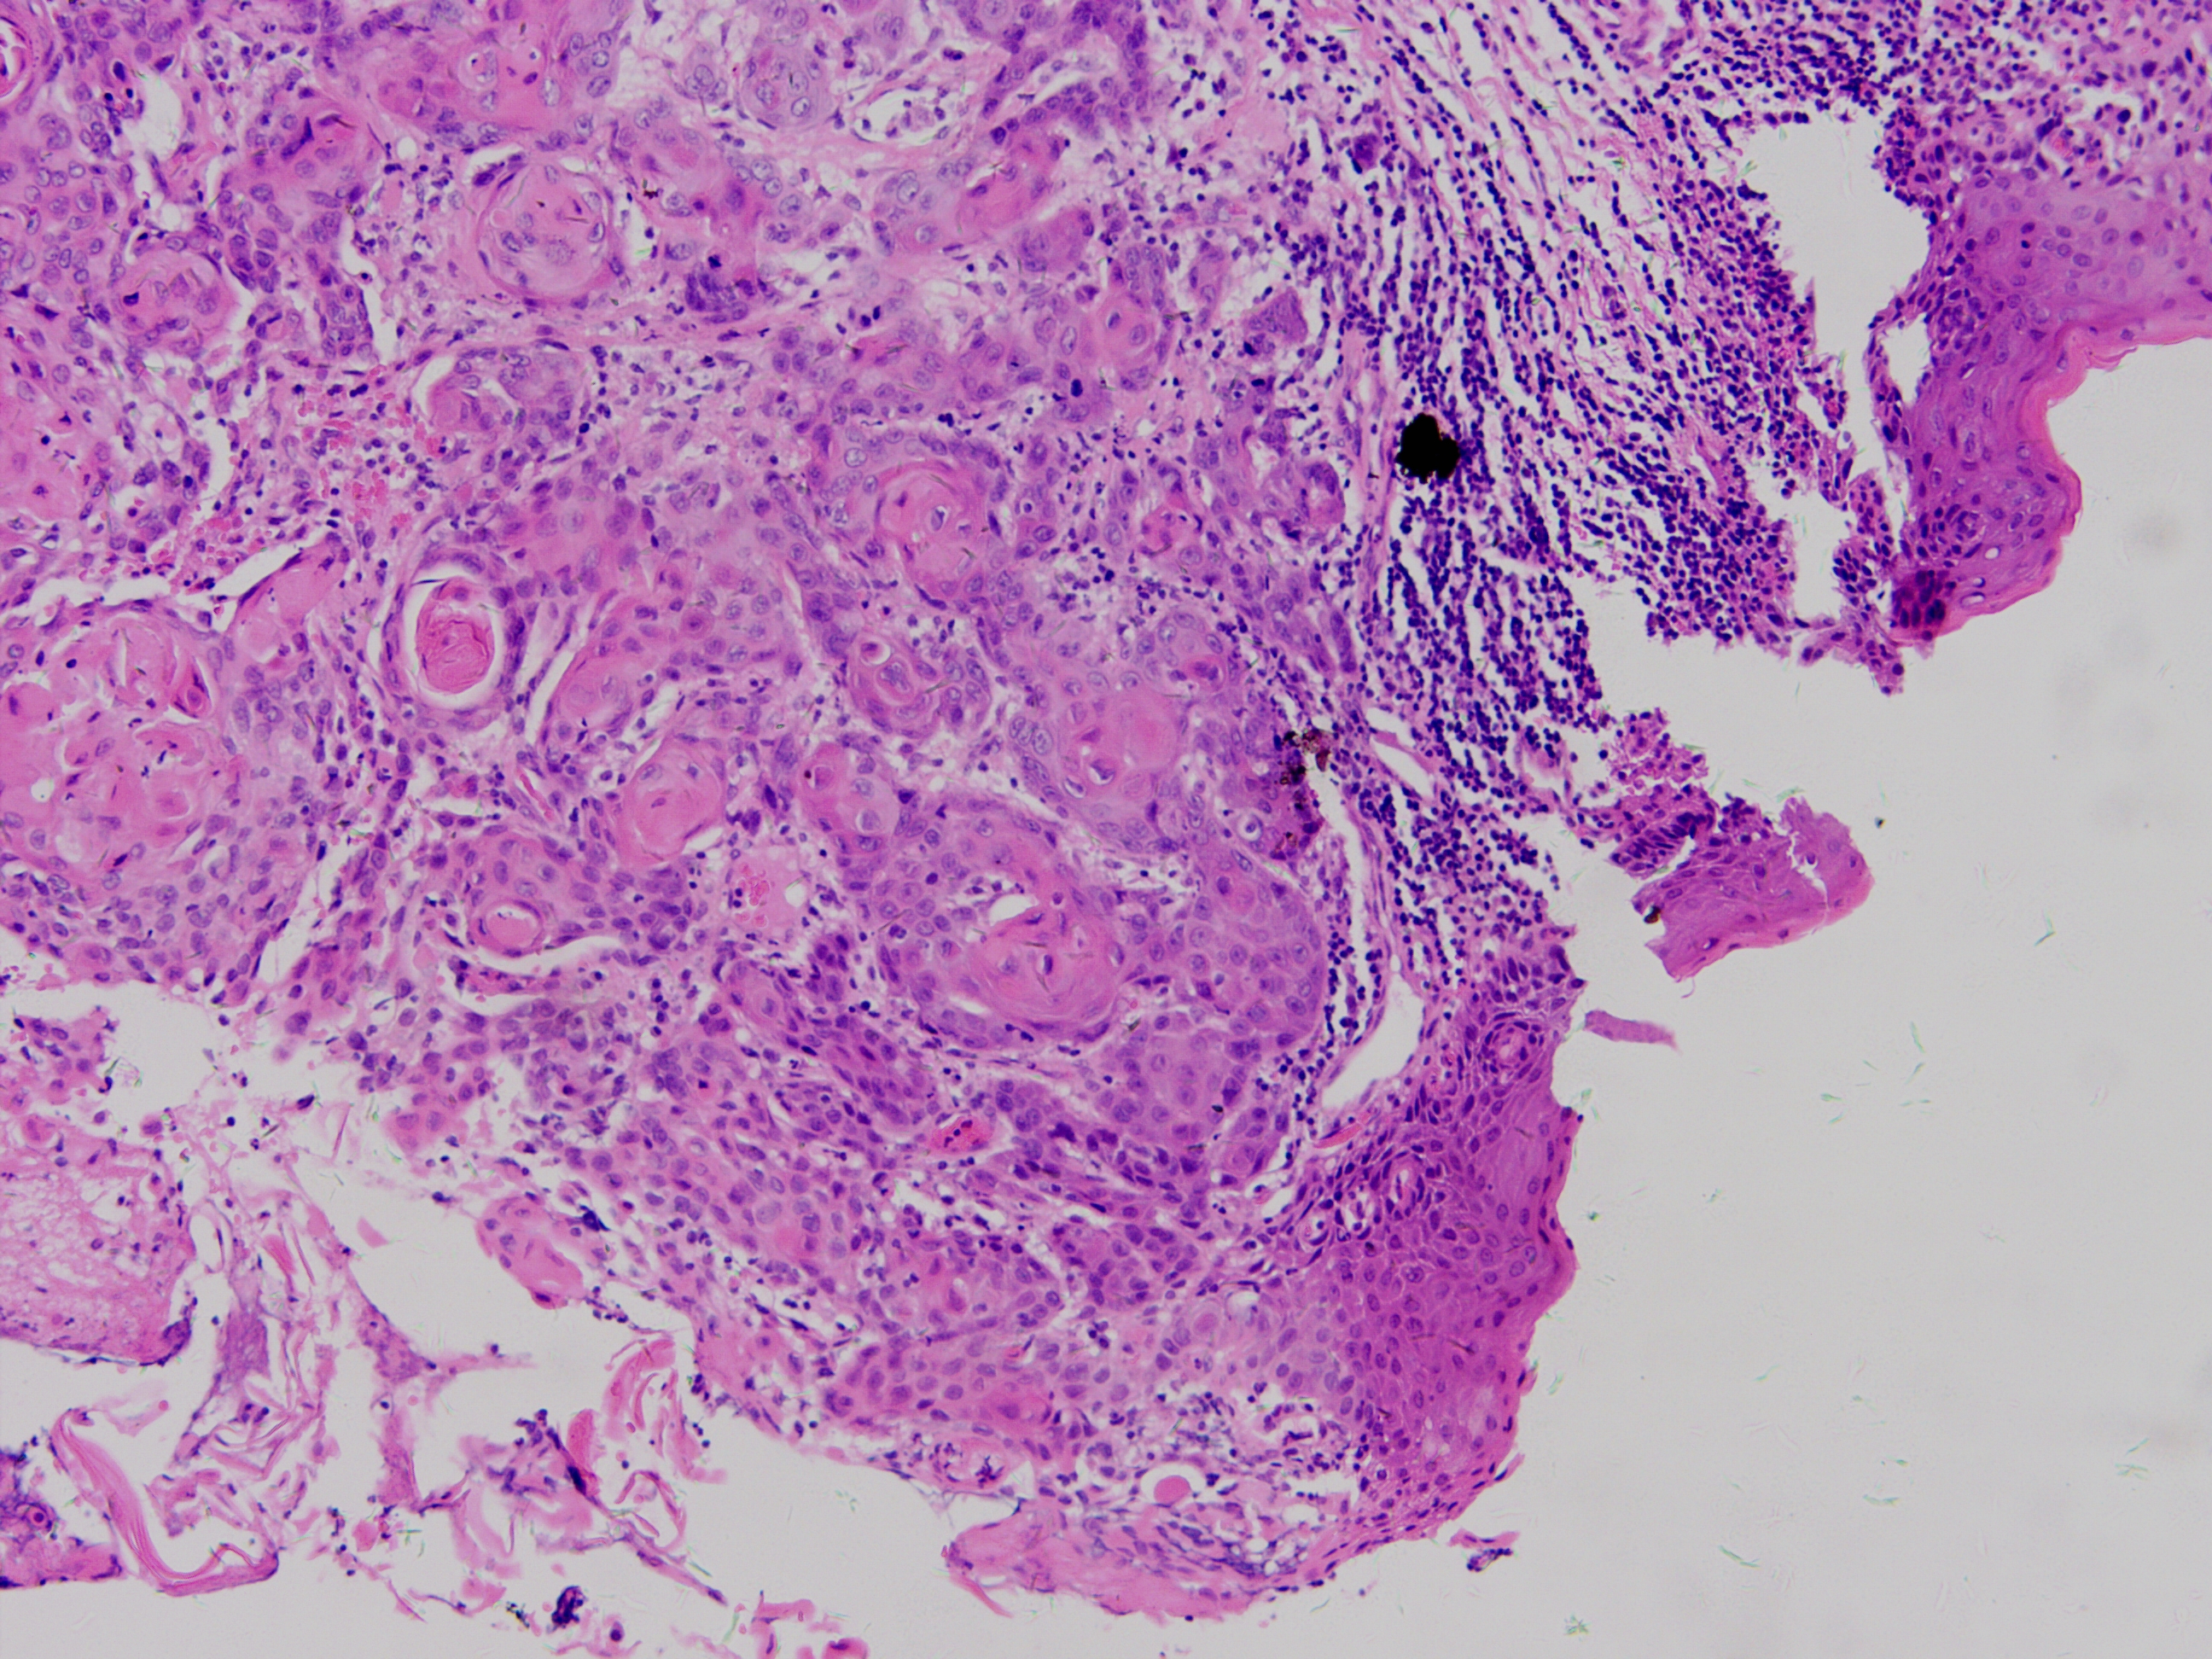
View 1: 10× objective.
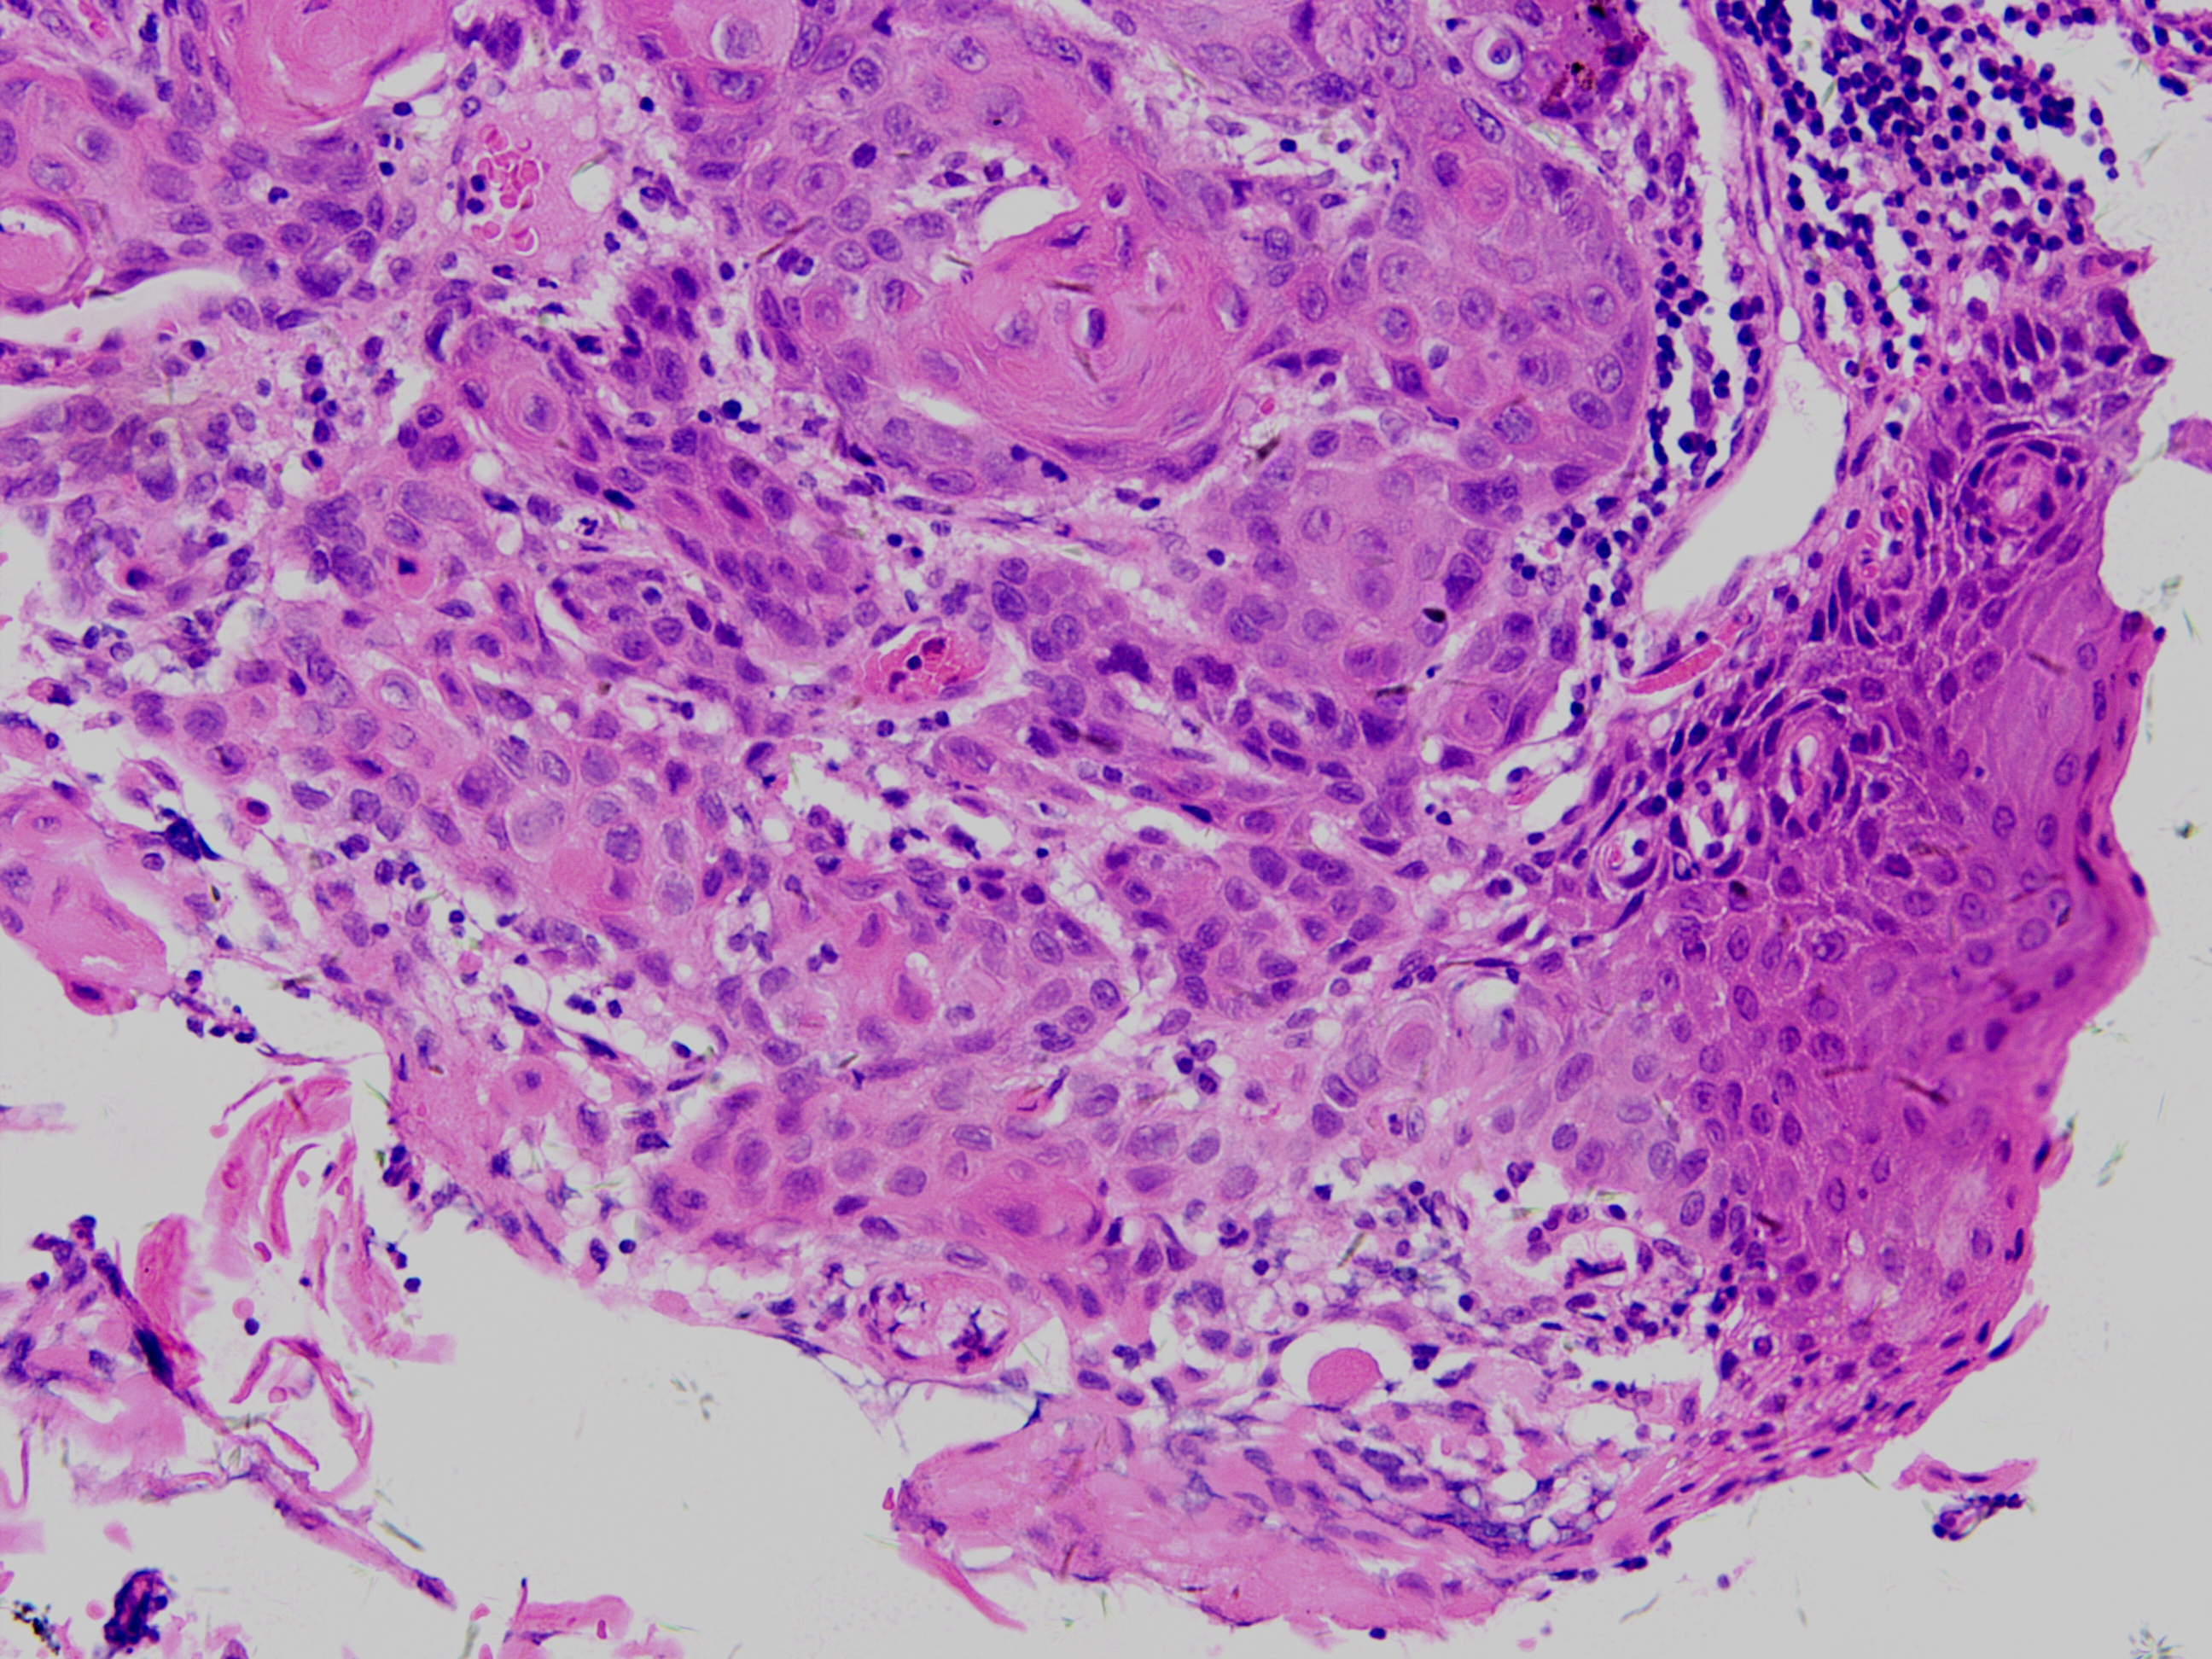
View 2: 20× objective.
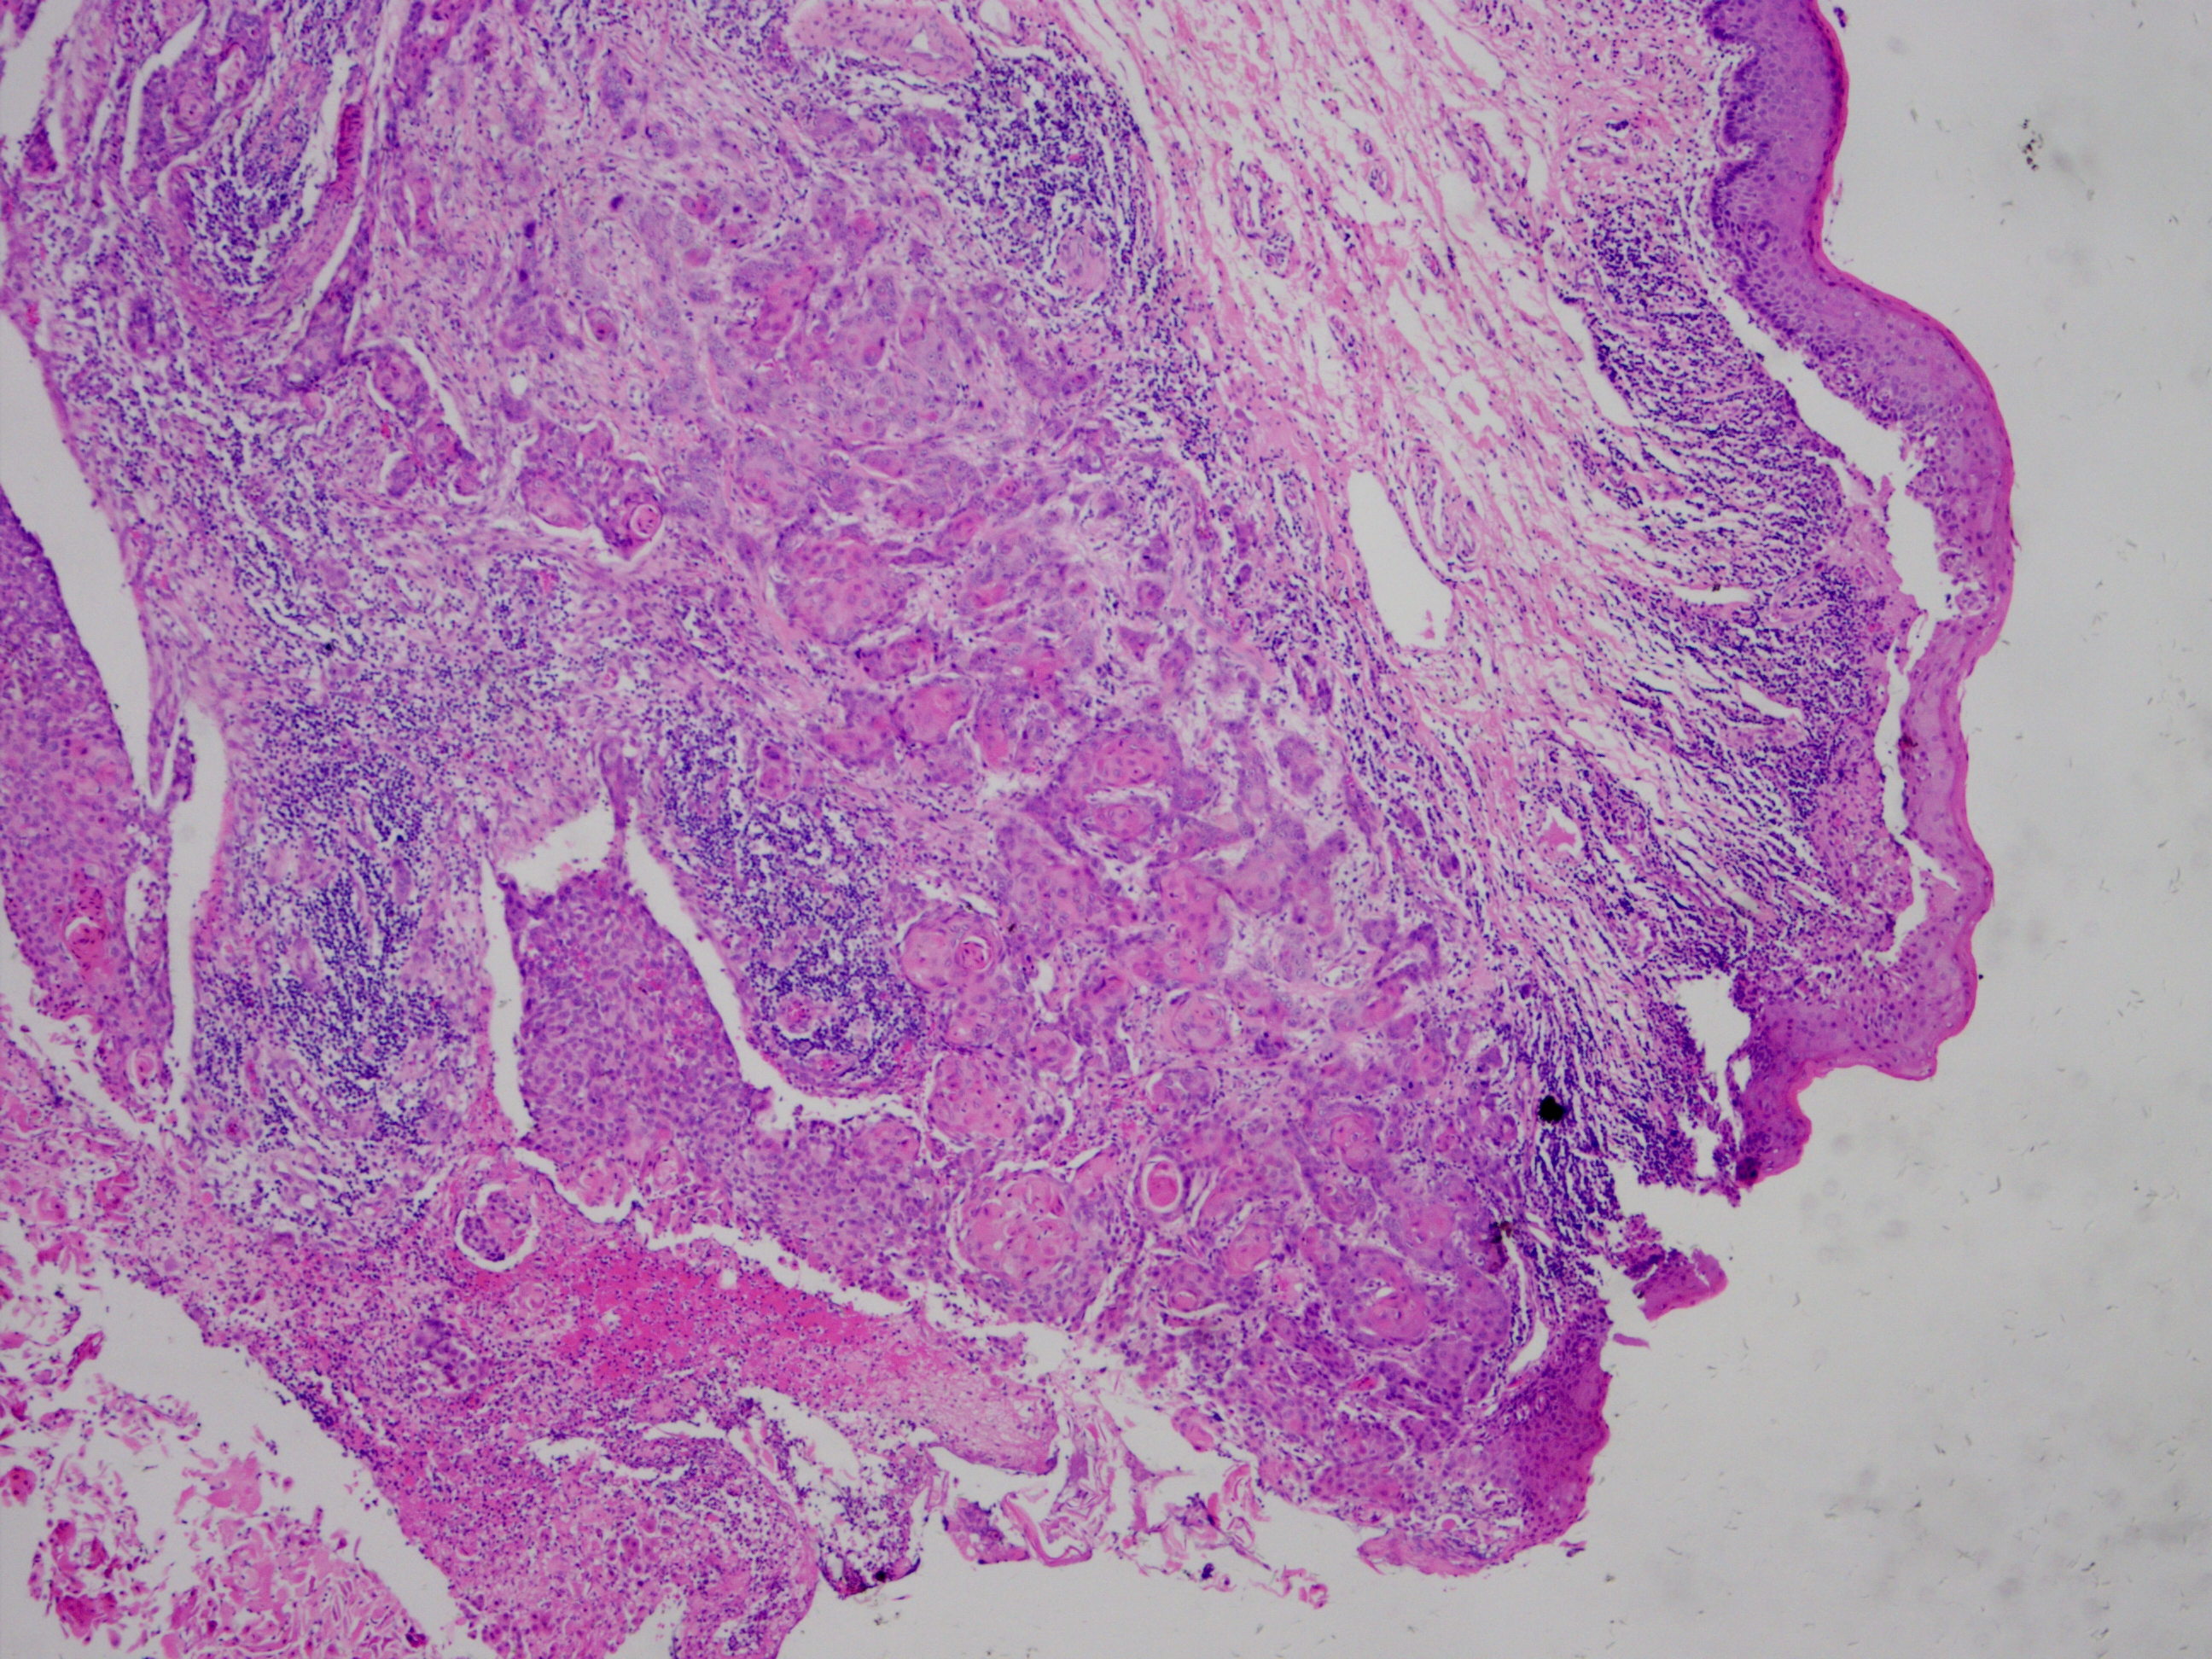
View 3: 4× objective.
Light microscopy, hematoxylin and eosin stain, tissue from the tongue. In view is the tumor.
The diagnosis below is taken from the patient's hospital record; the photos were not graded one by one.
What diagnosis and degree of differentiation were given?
Squamous cell carcinoma, moderately differentiated.